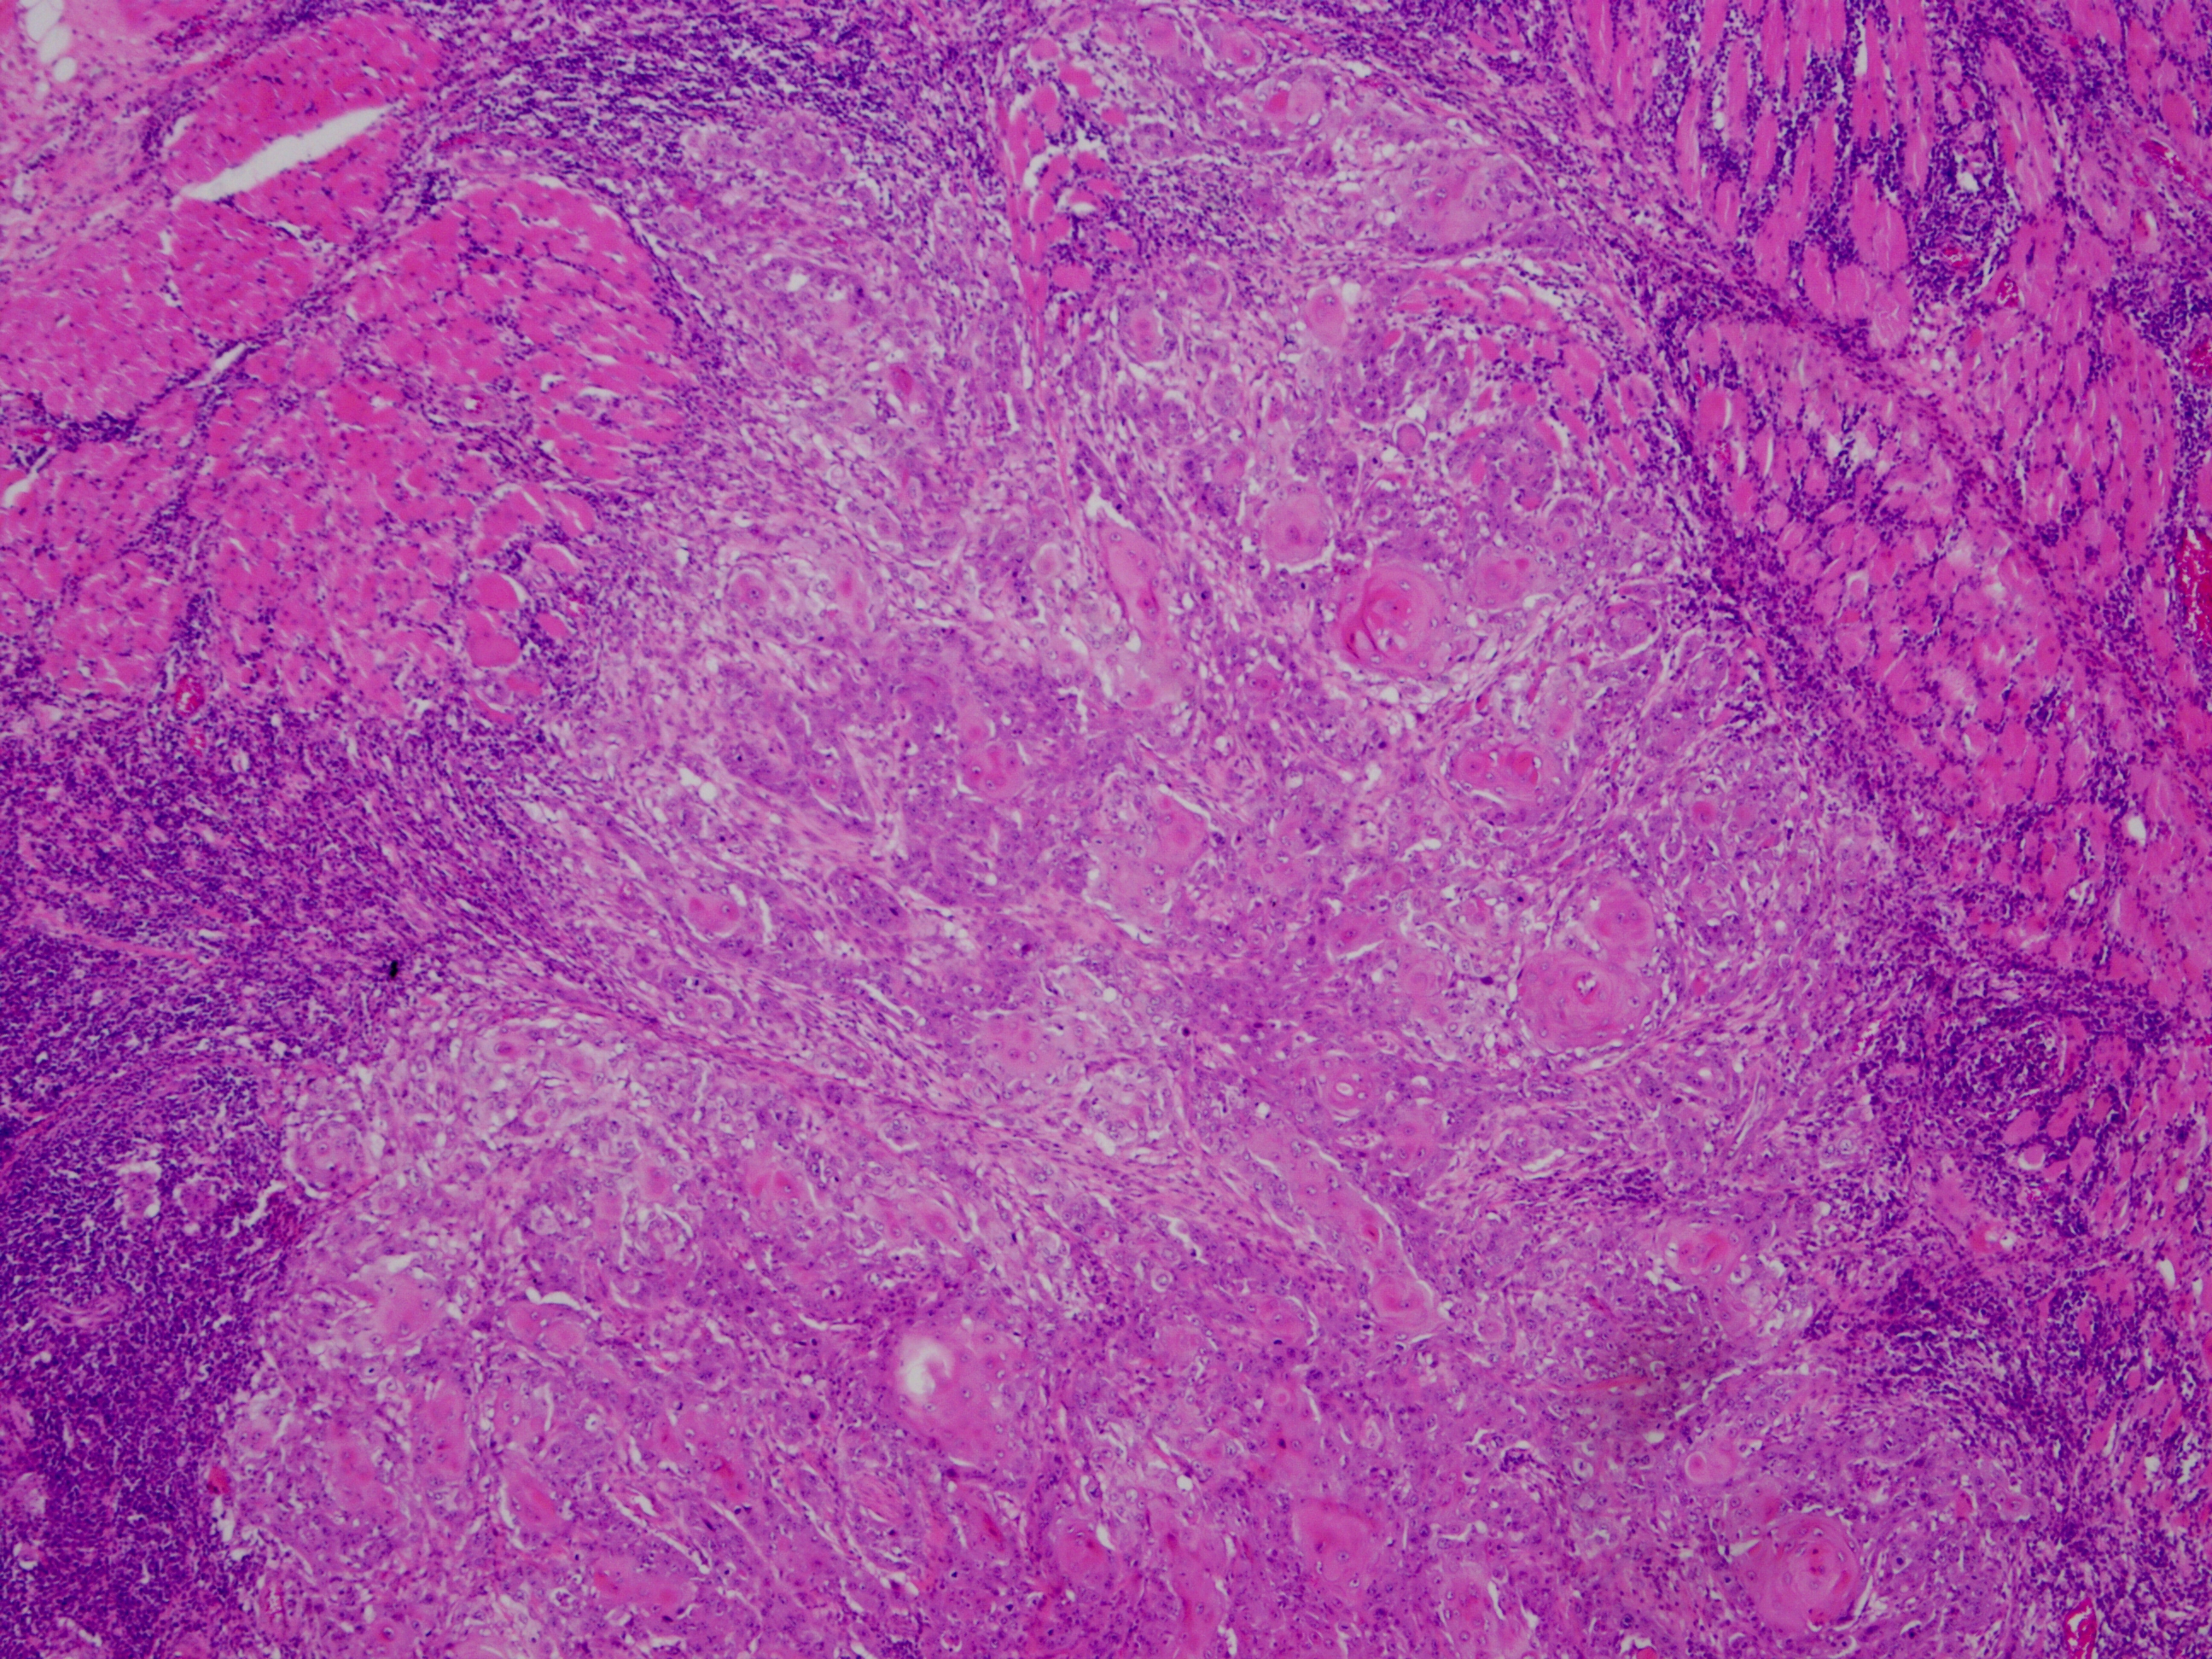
Image 1: H&E stain, total magnification 40×.
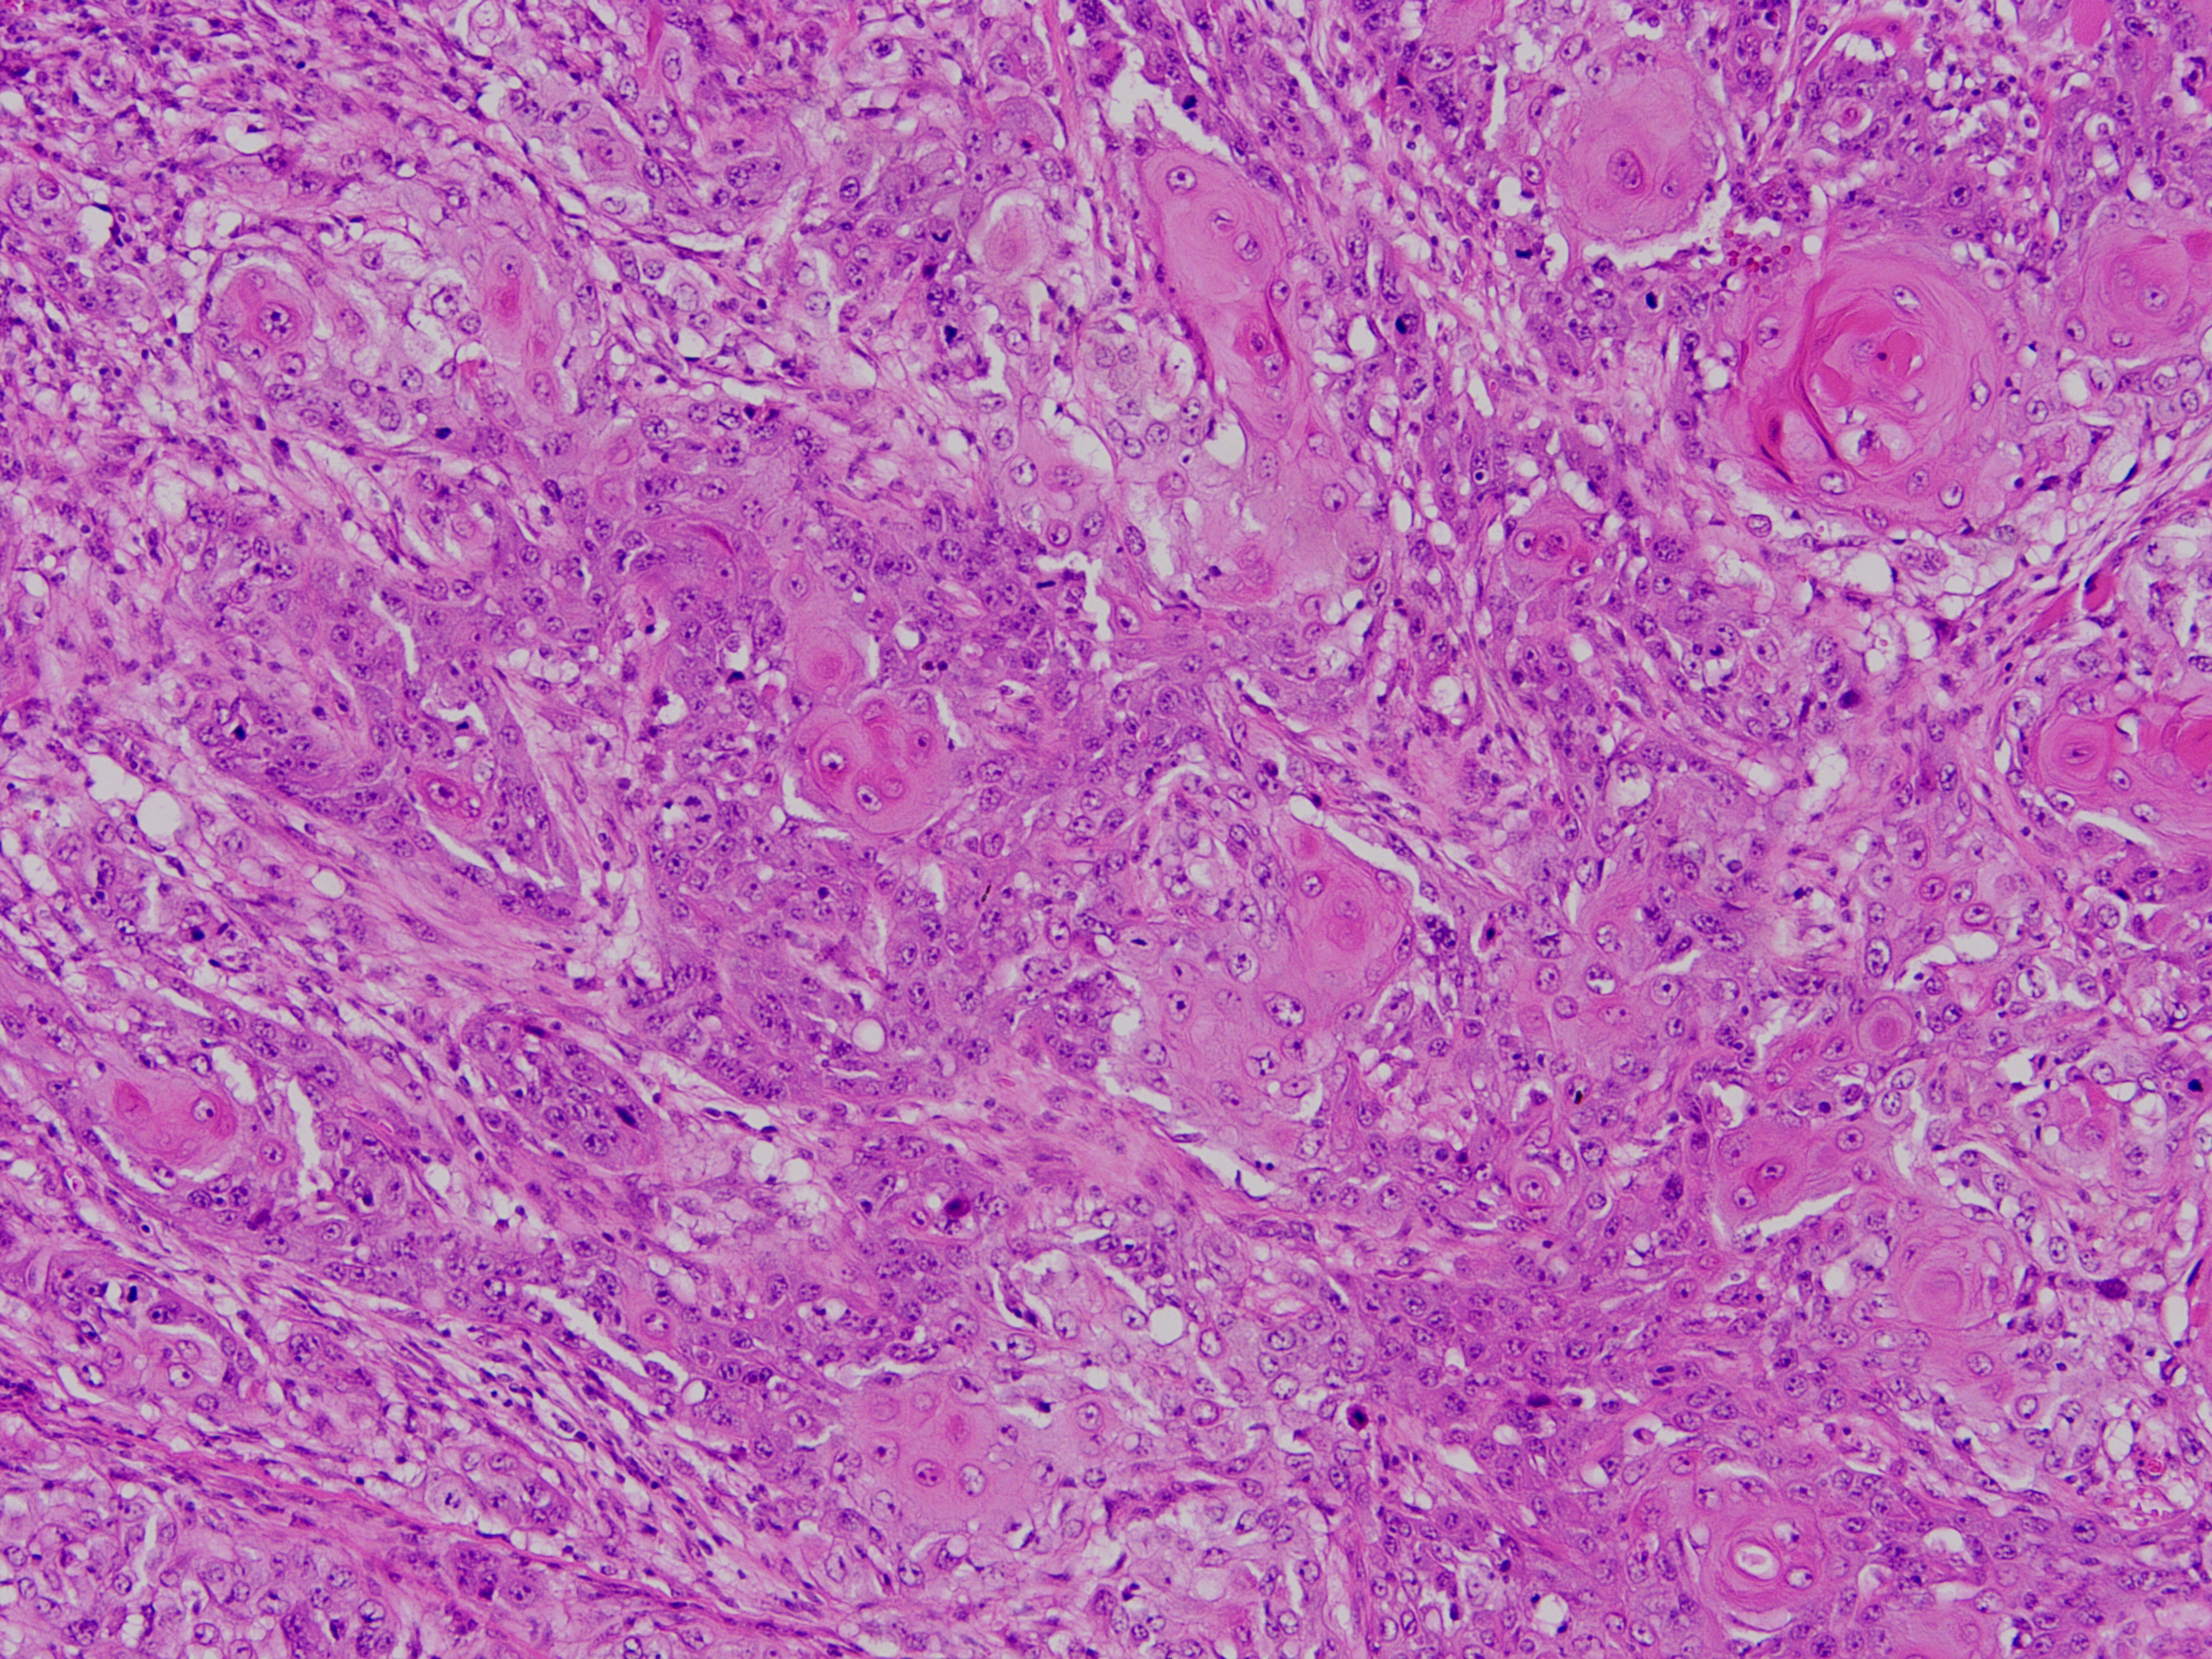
Image 2: H&E stain, total magnification 100×.
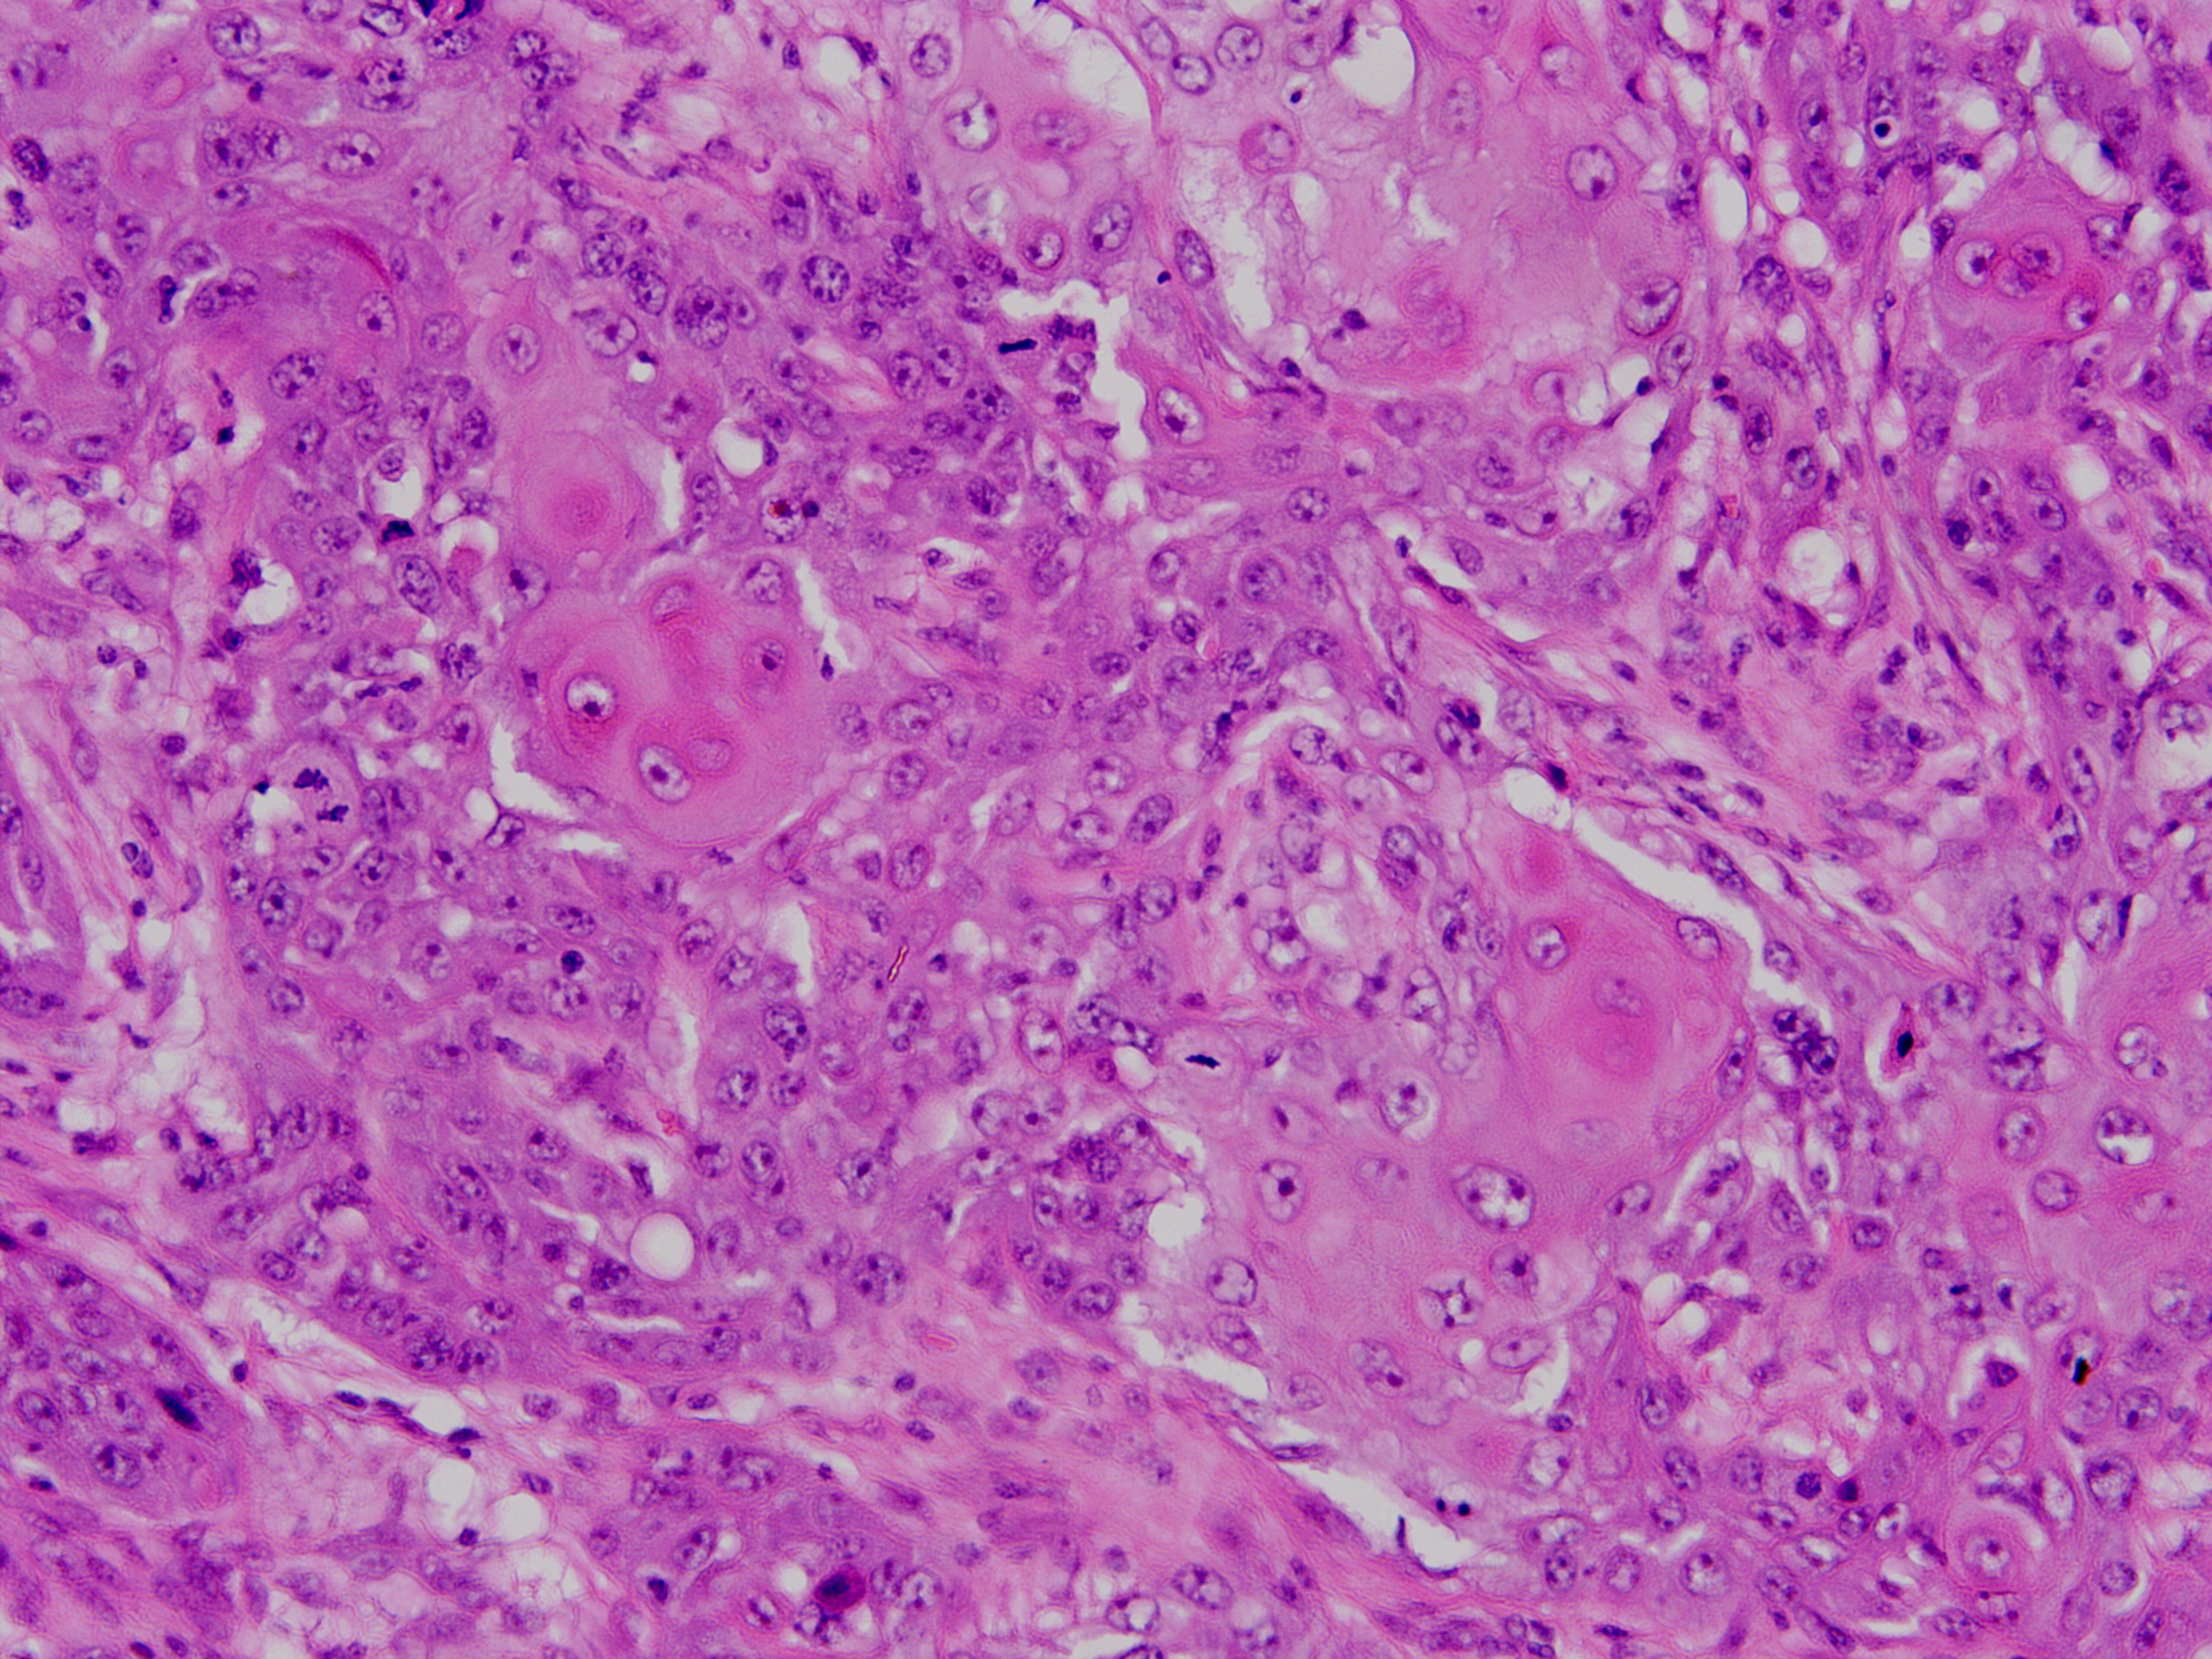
Image 3: H&E stain, total magnification 200×.
Paraffin section from the gingiva or jaw, H&E: three views of one area from the core of the tumor.
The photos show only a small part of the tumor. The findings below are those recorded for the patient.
{"diagnosis": "oral squamous cell carcinoma", "differentiation": "moderately differentiated", "recorded_in_chart": {"vascular_invasion": false, "perineural_invasion": false, "lymph_node_metastasis": true, "surgical_margin": "negative"}}